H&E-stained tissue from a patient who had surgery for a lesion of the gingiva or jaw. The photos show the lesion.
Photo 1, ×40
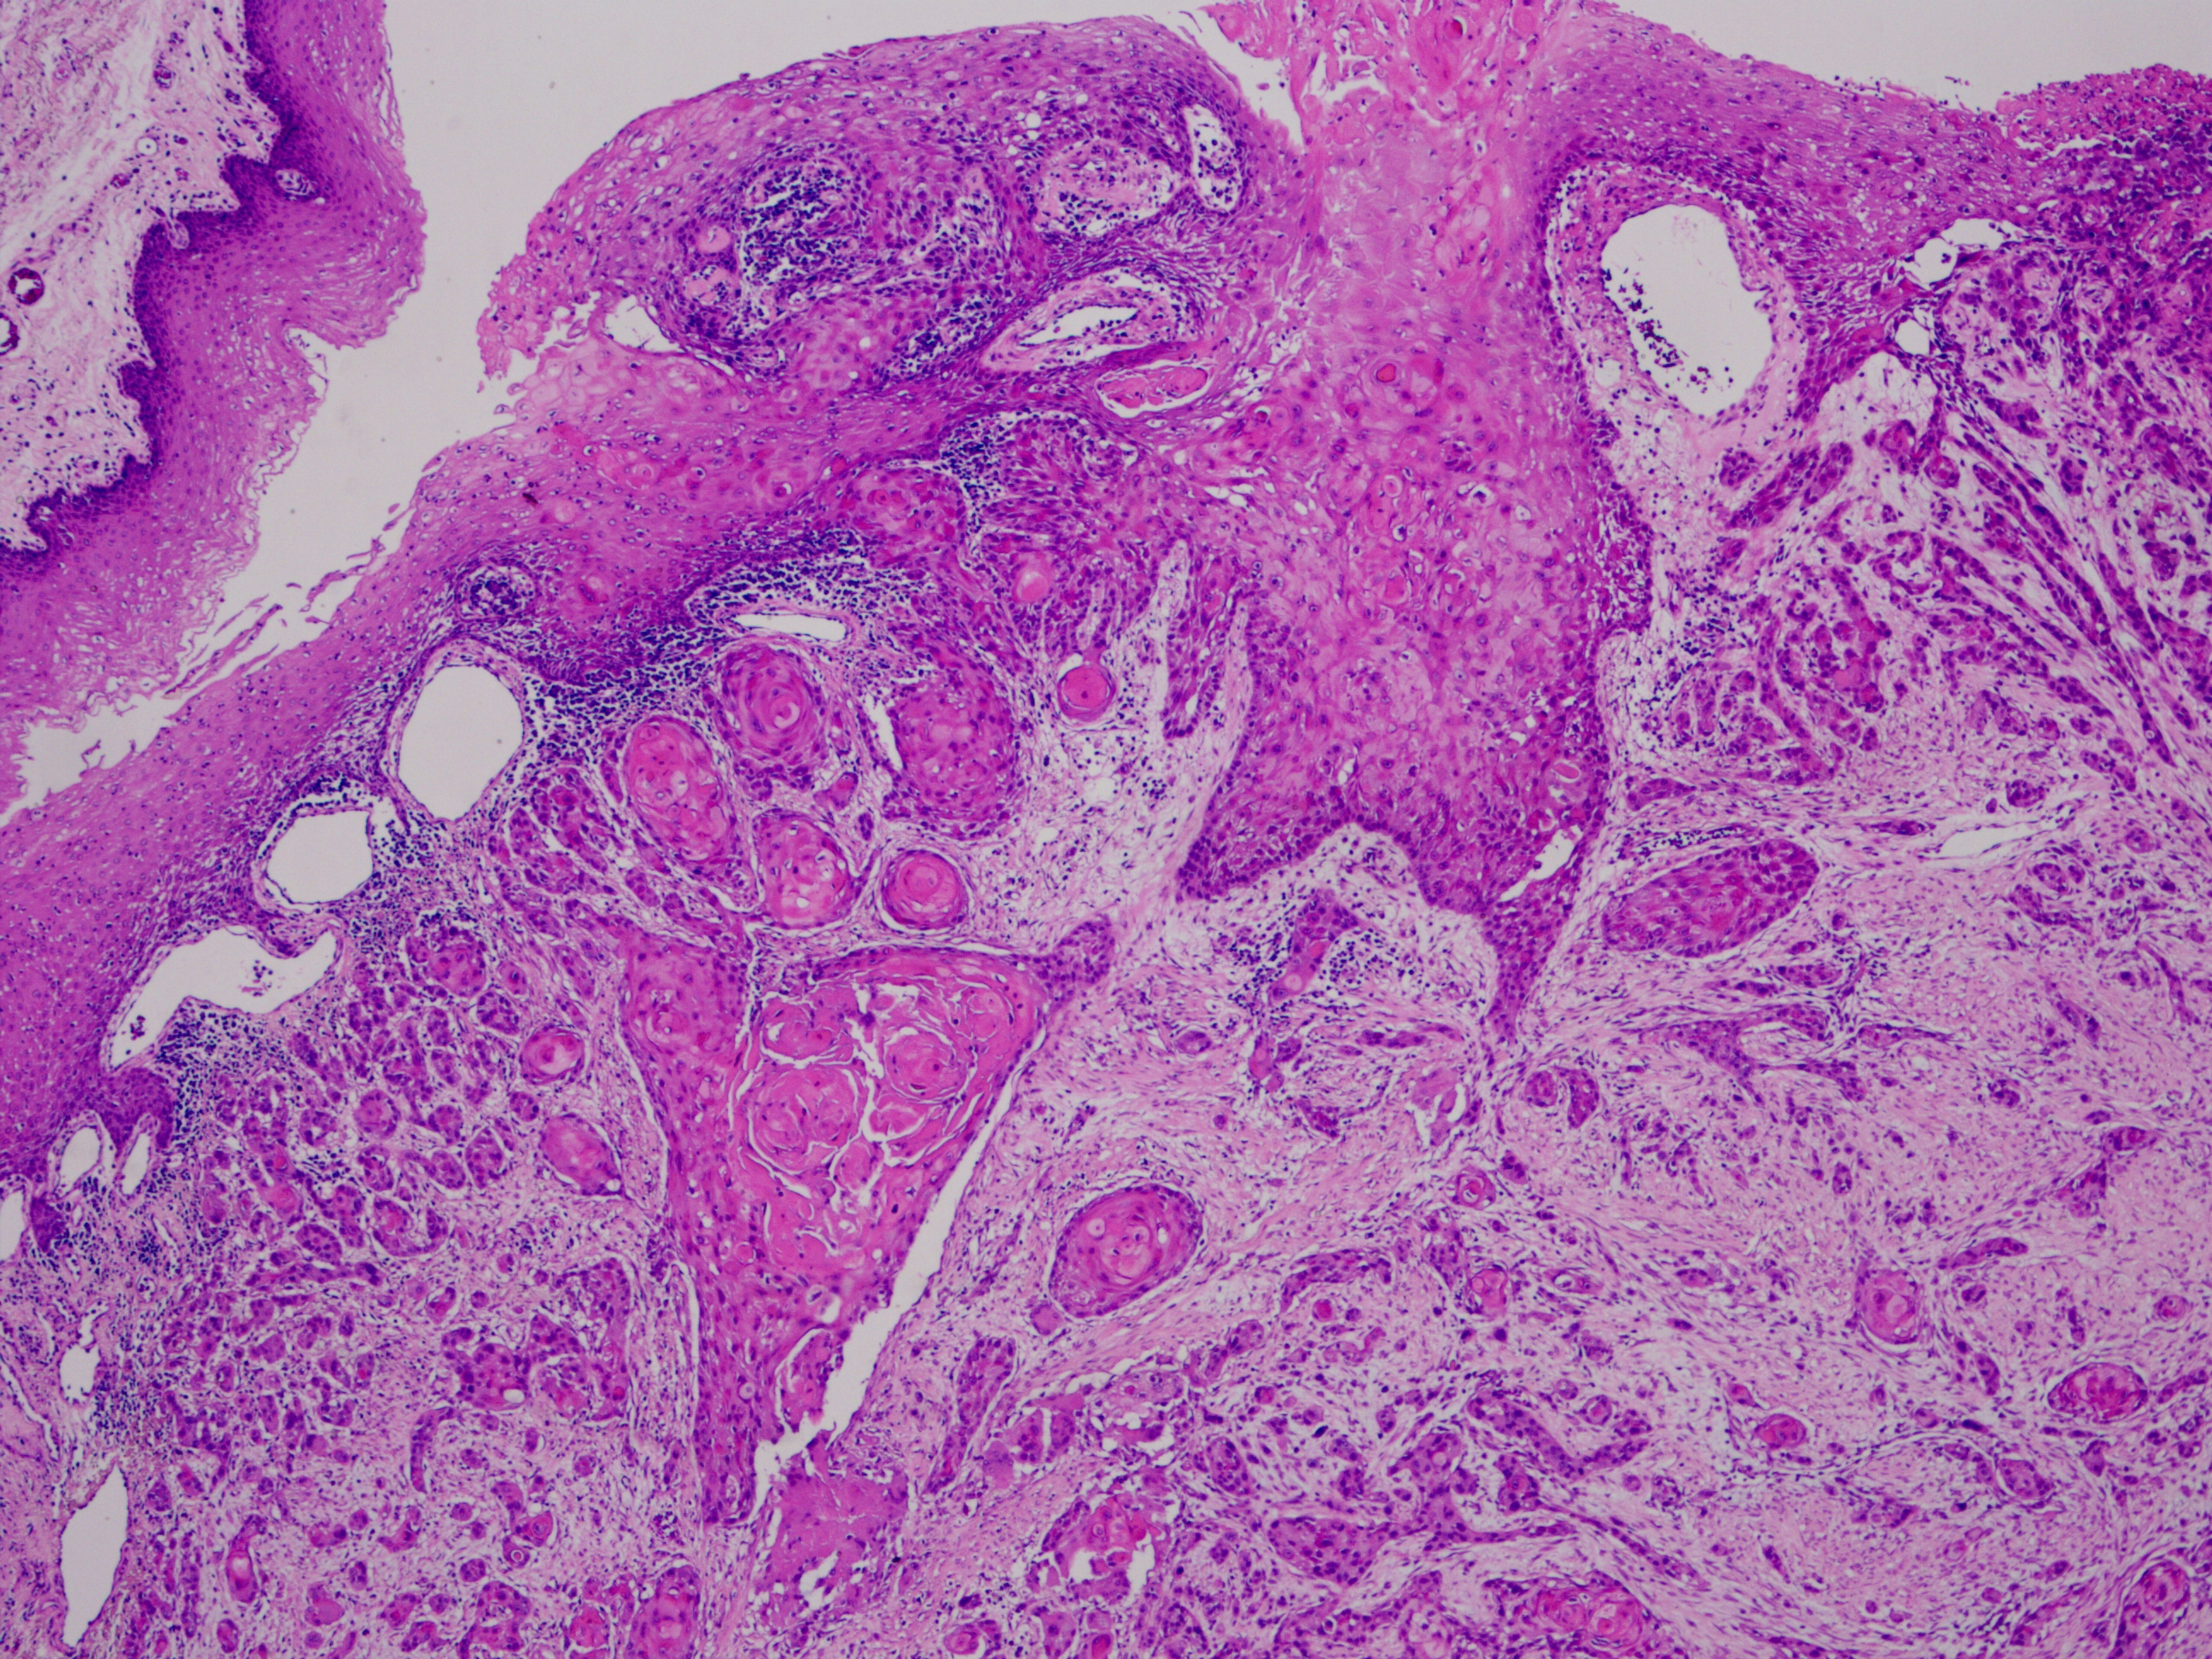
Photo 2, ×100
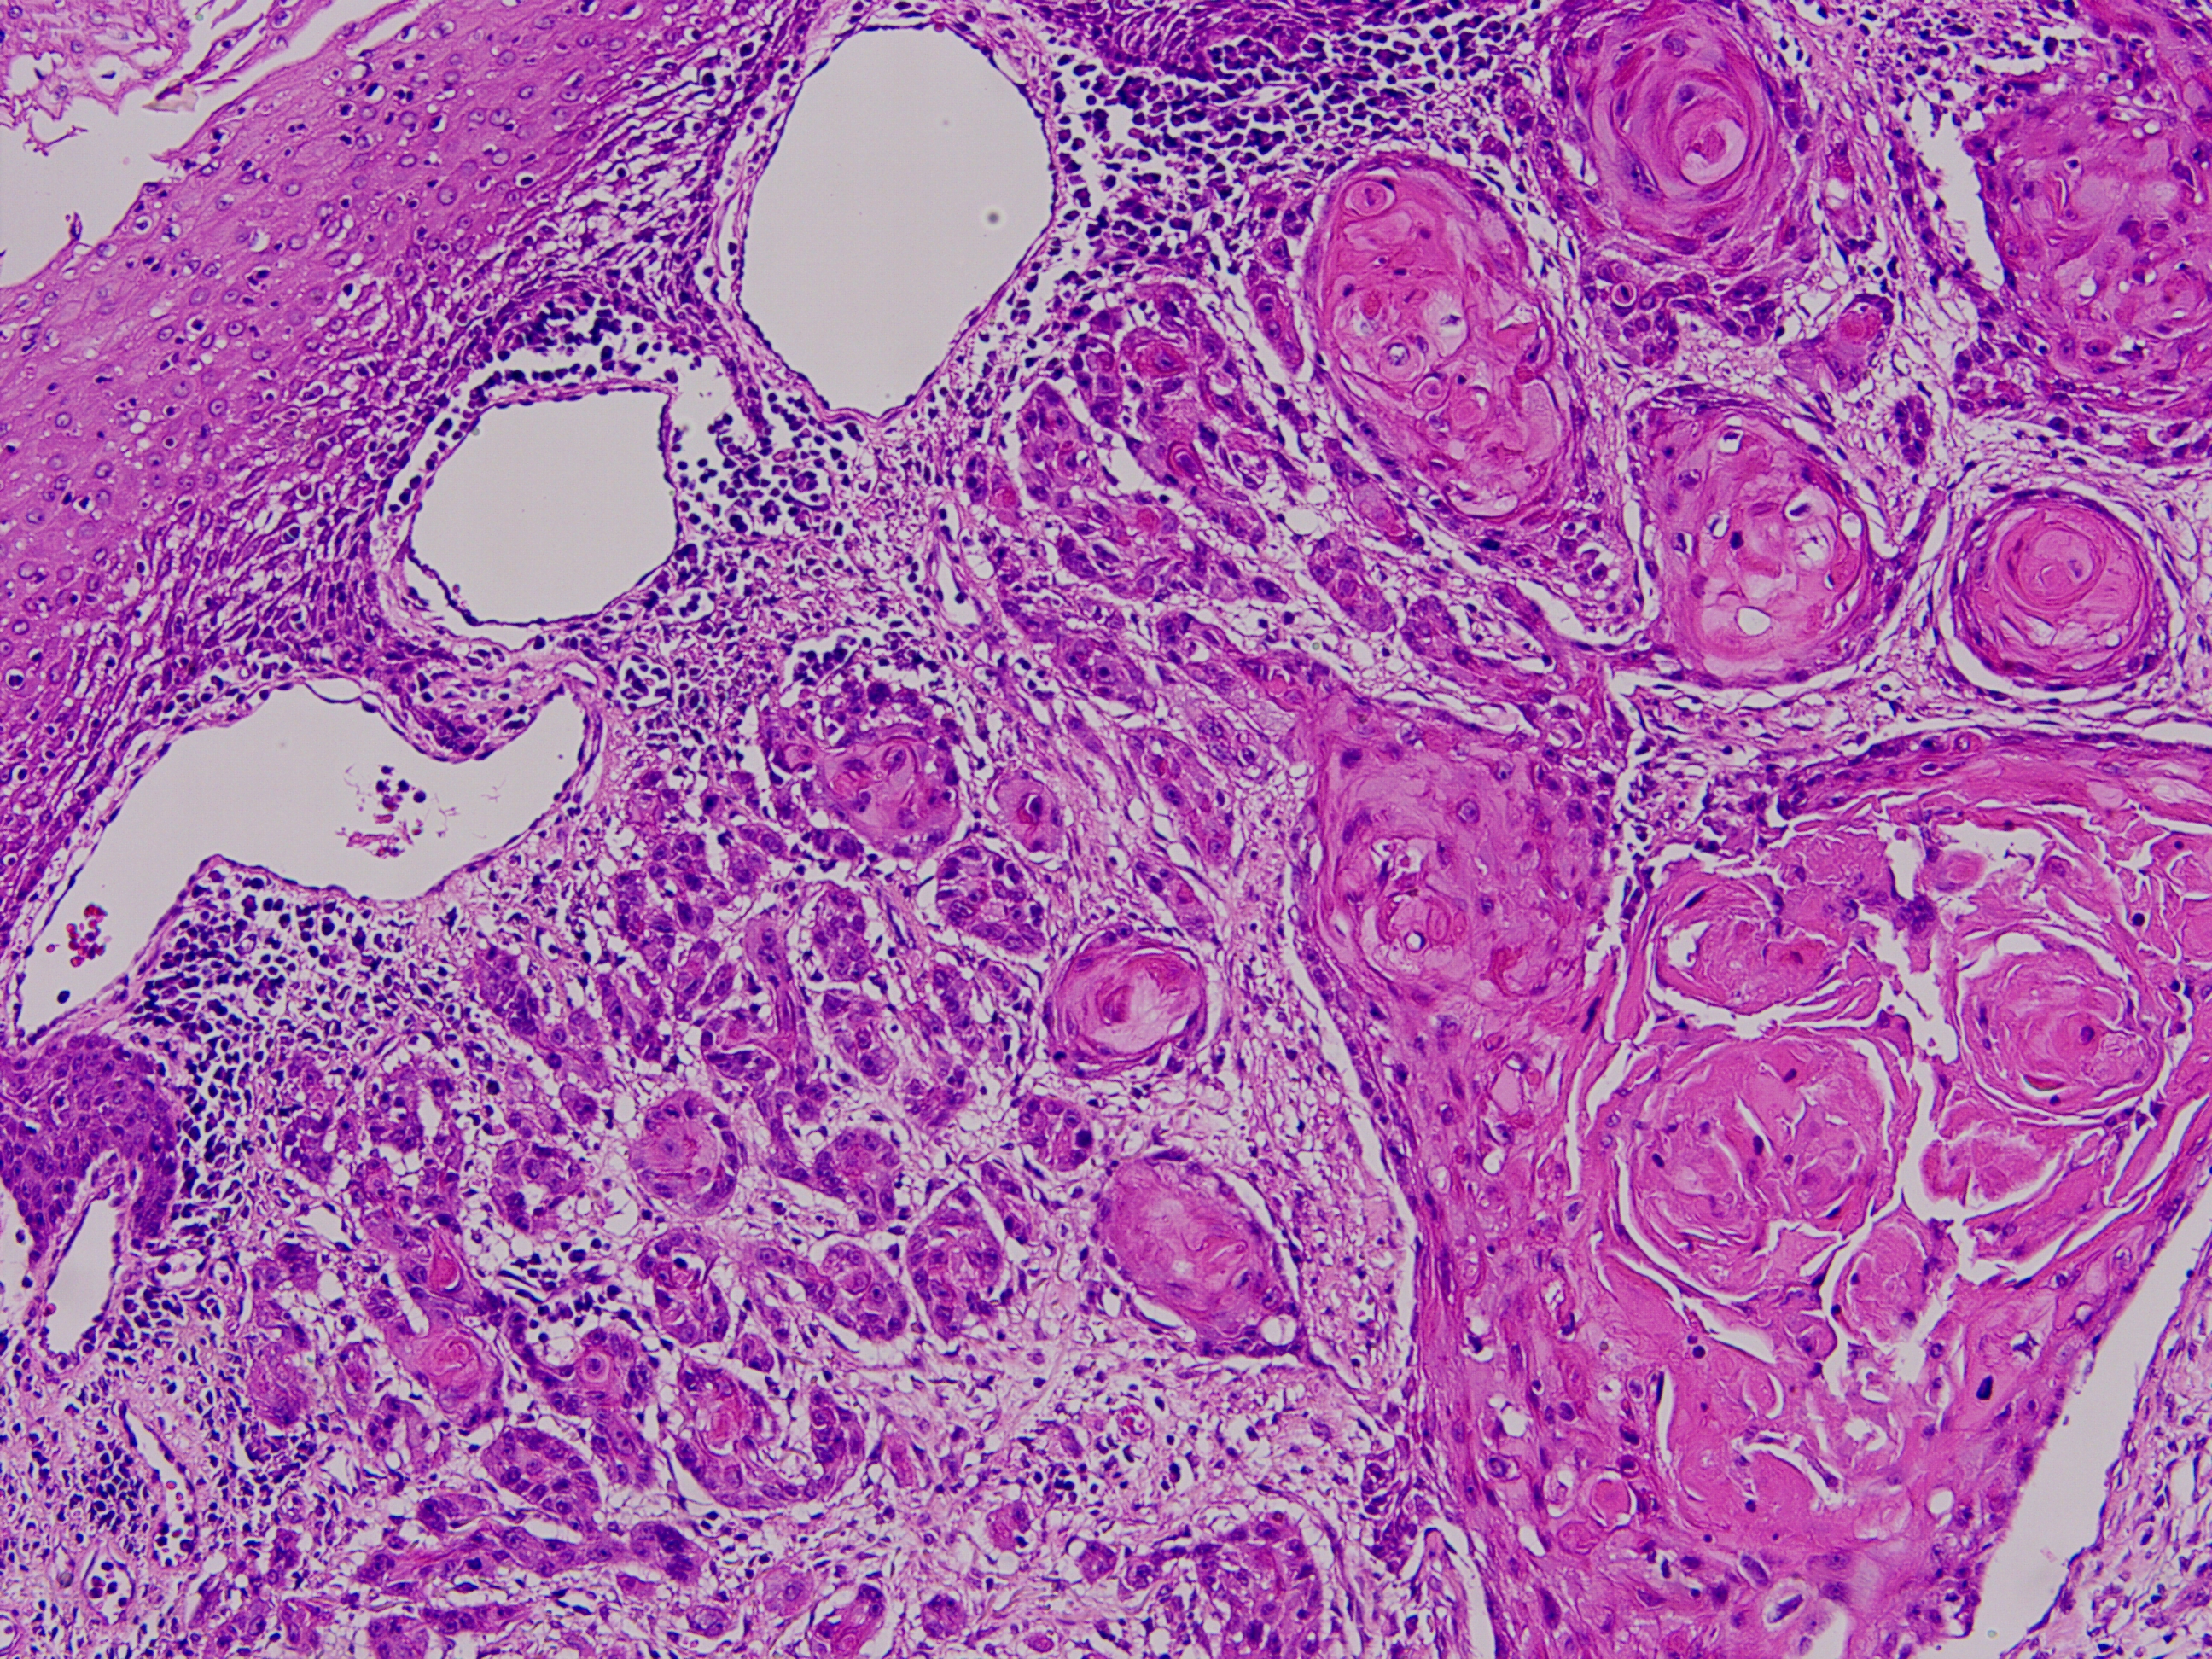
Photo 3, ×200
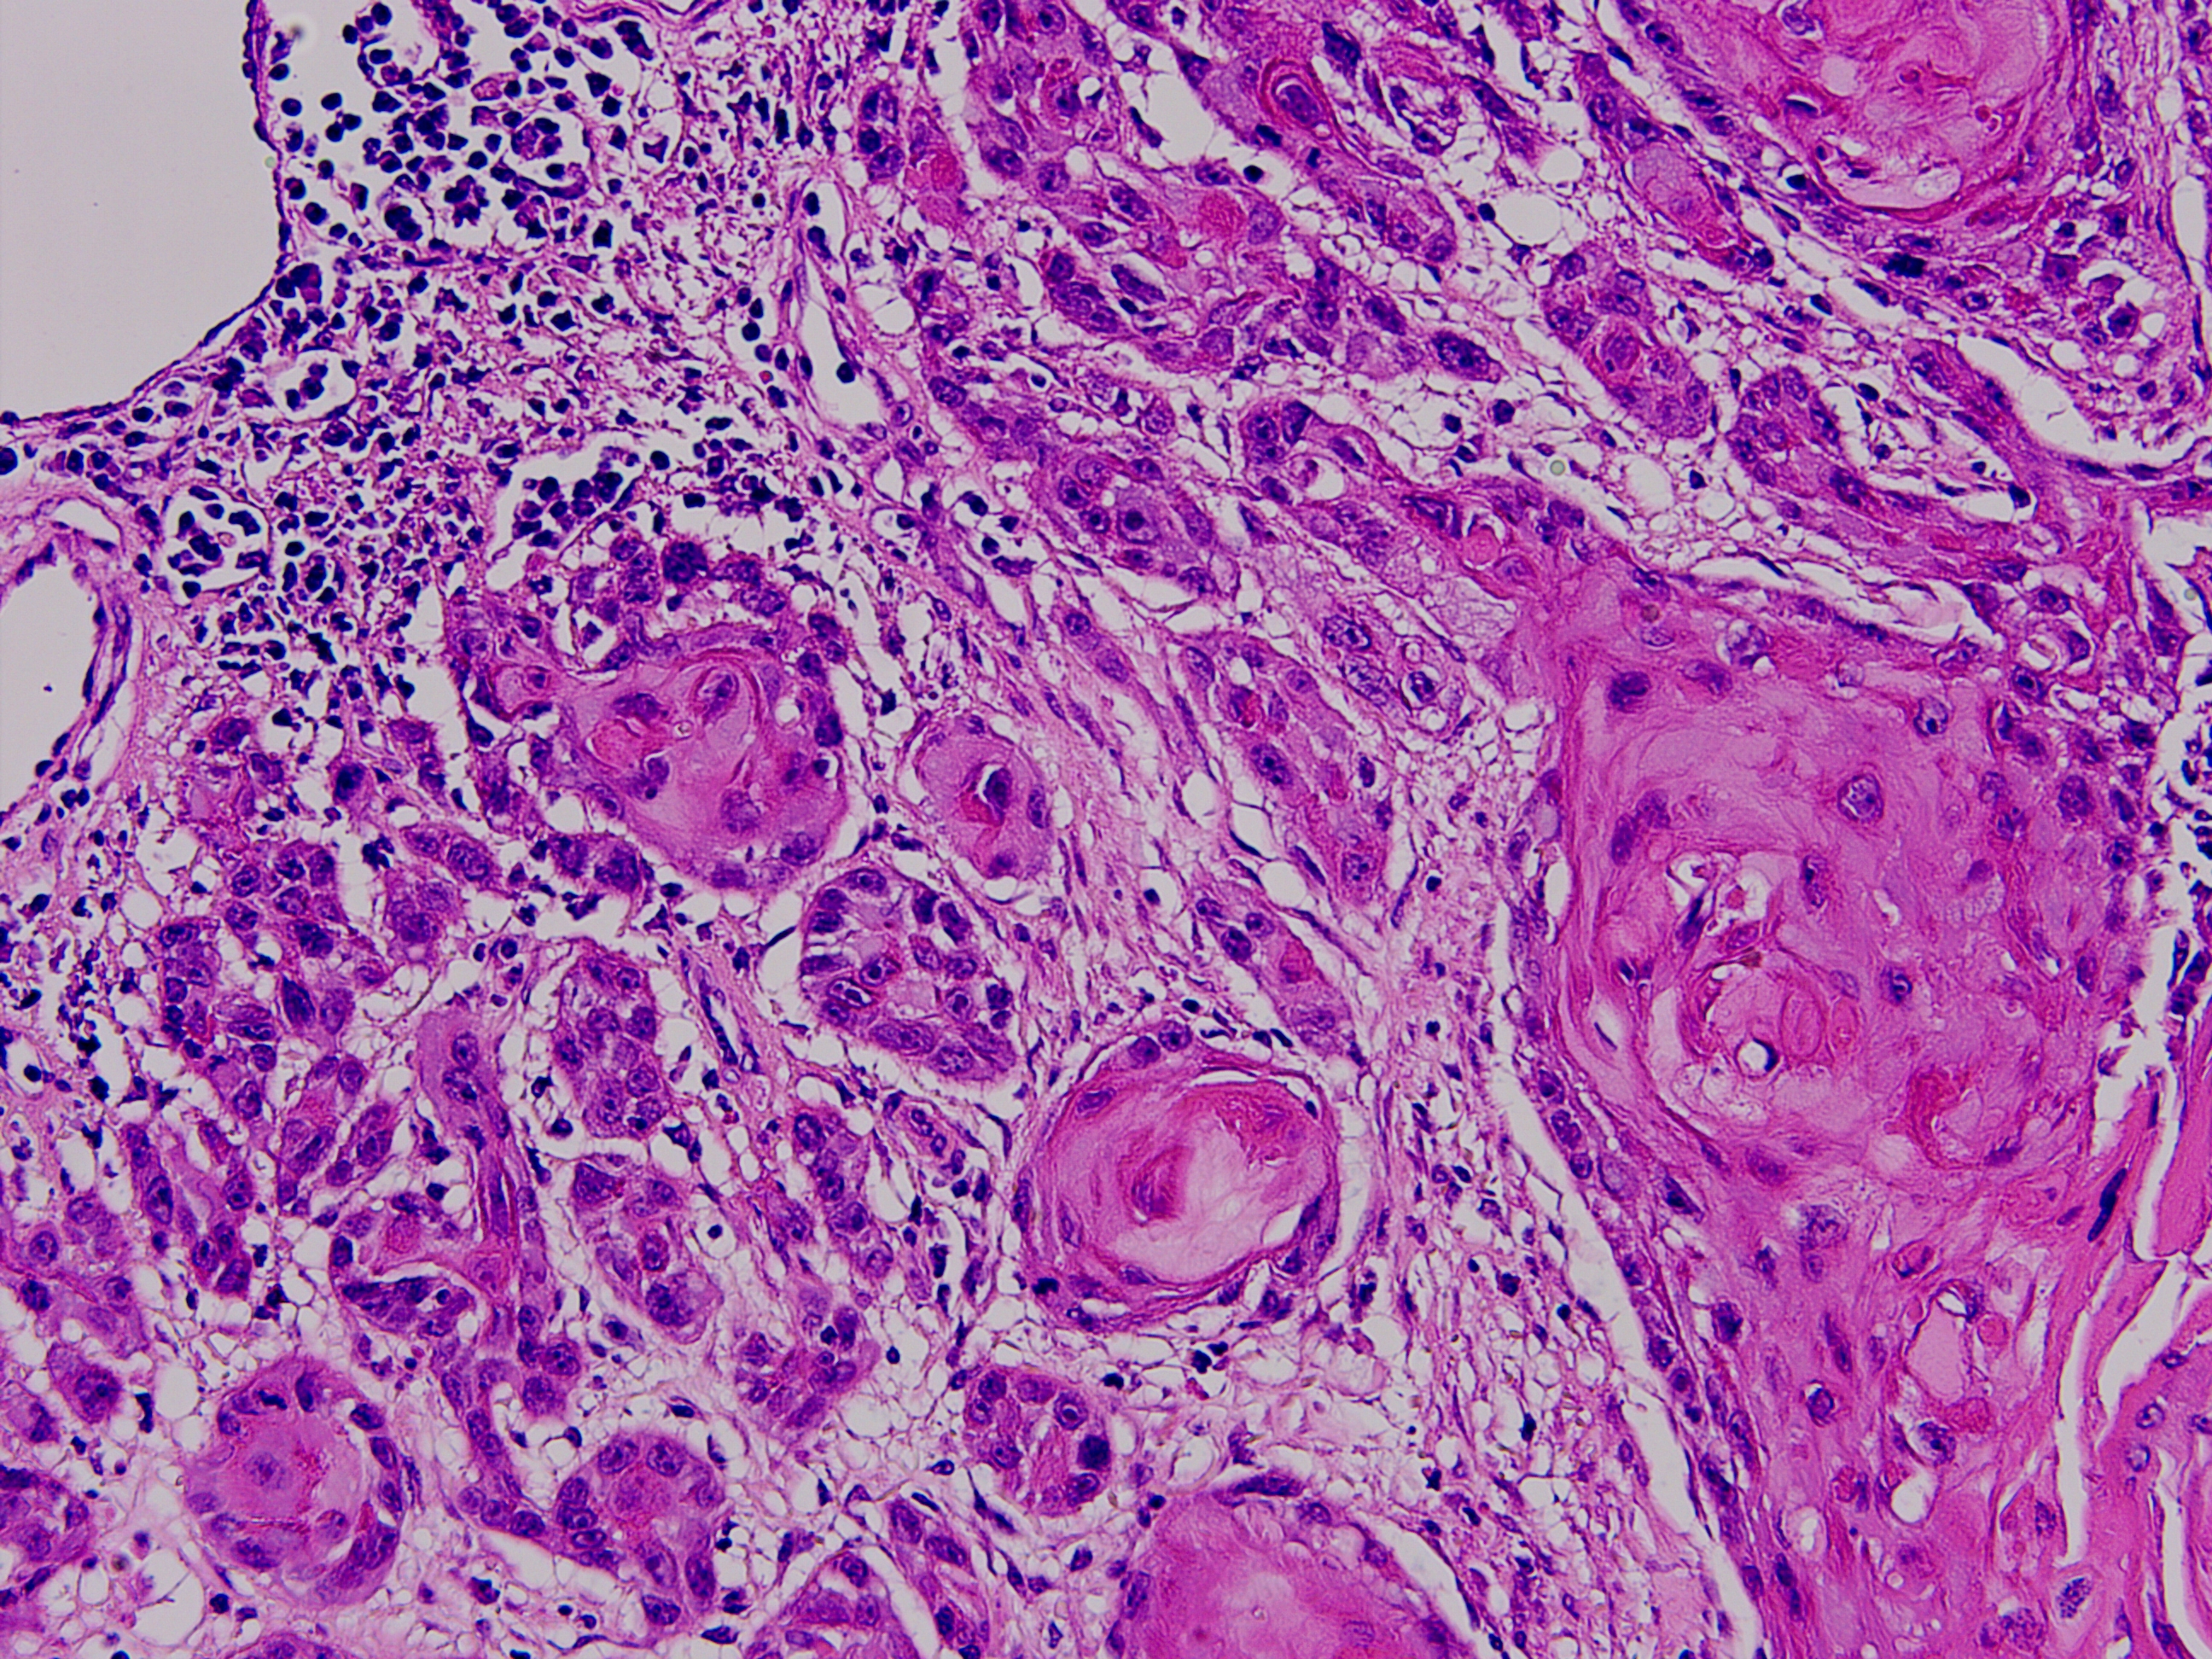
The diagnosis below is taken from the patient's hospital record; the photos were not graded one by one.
The patient's tumor was reported as oral squamous cell carcinoma, moderately differentiated.